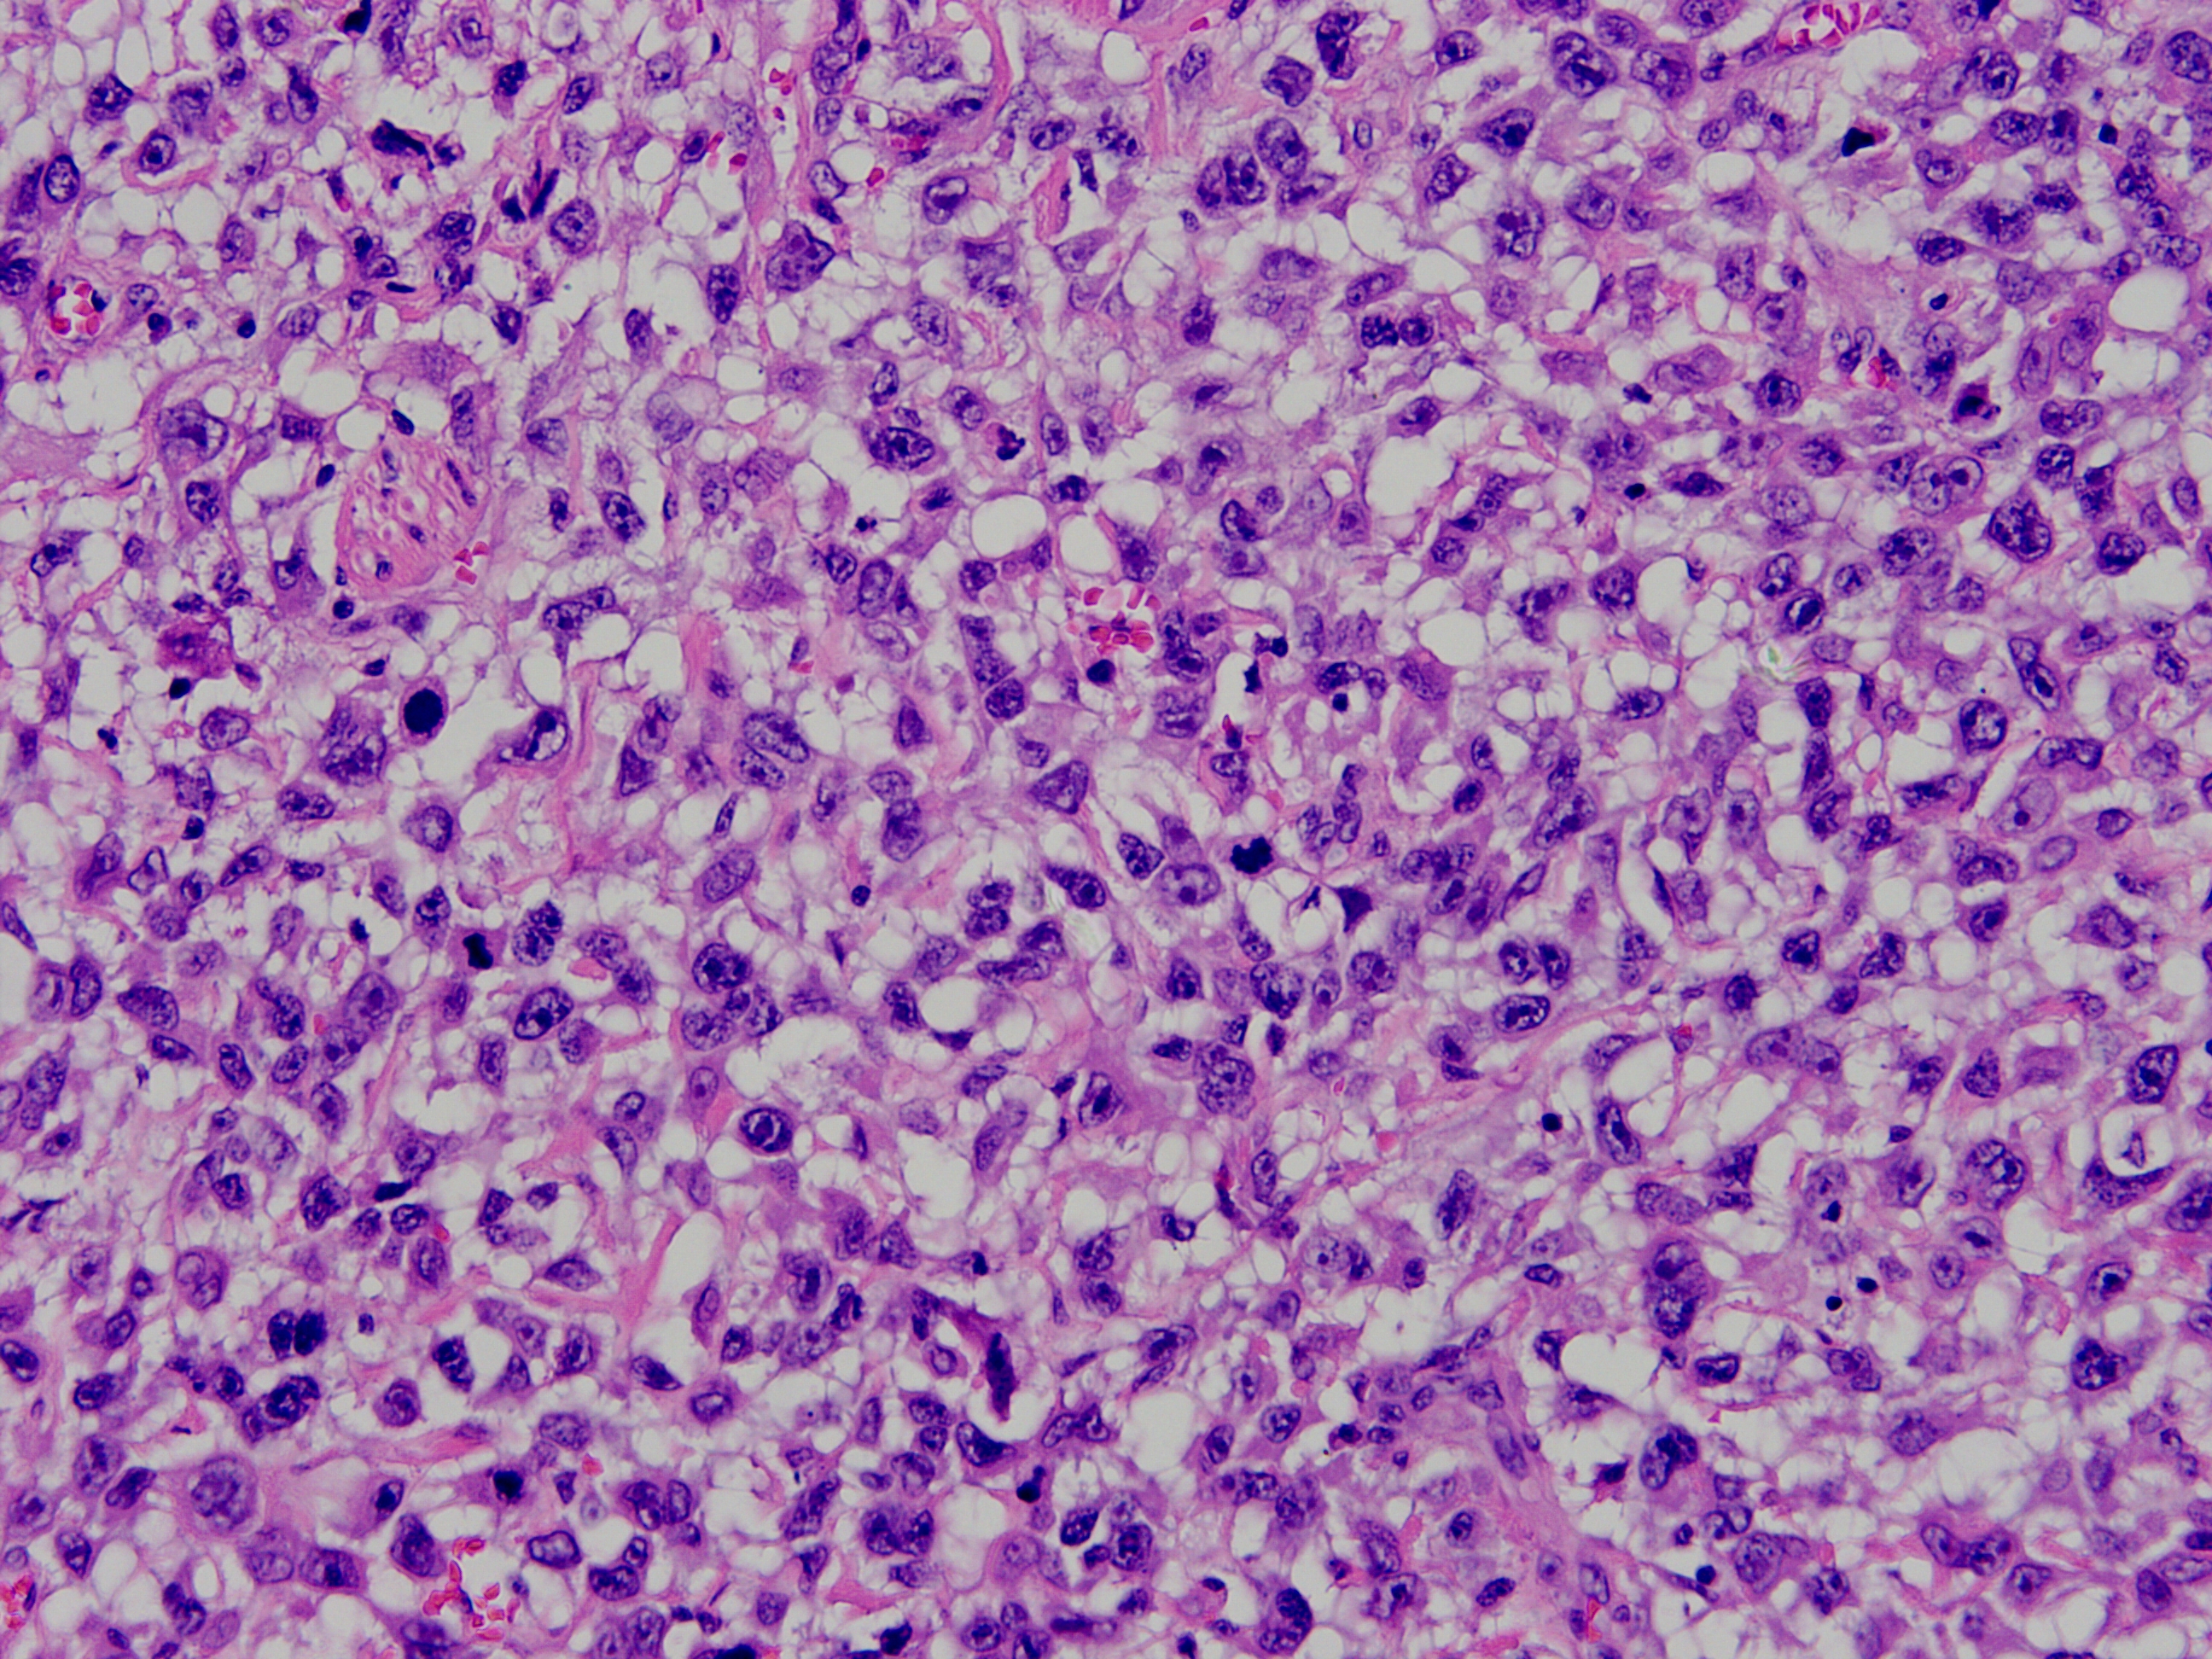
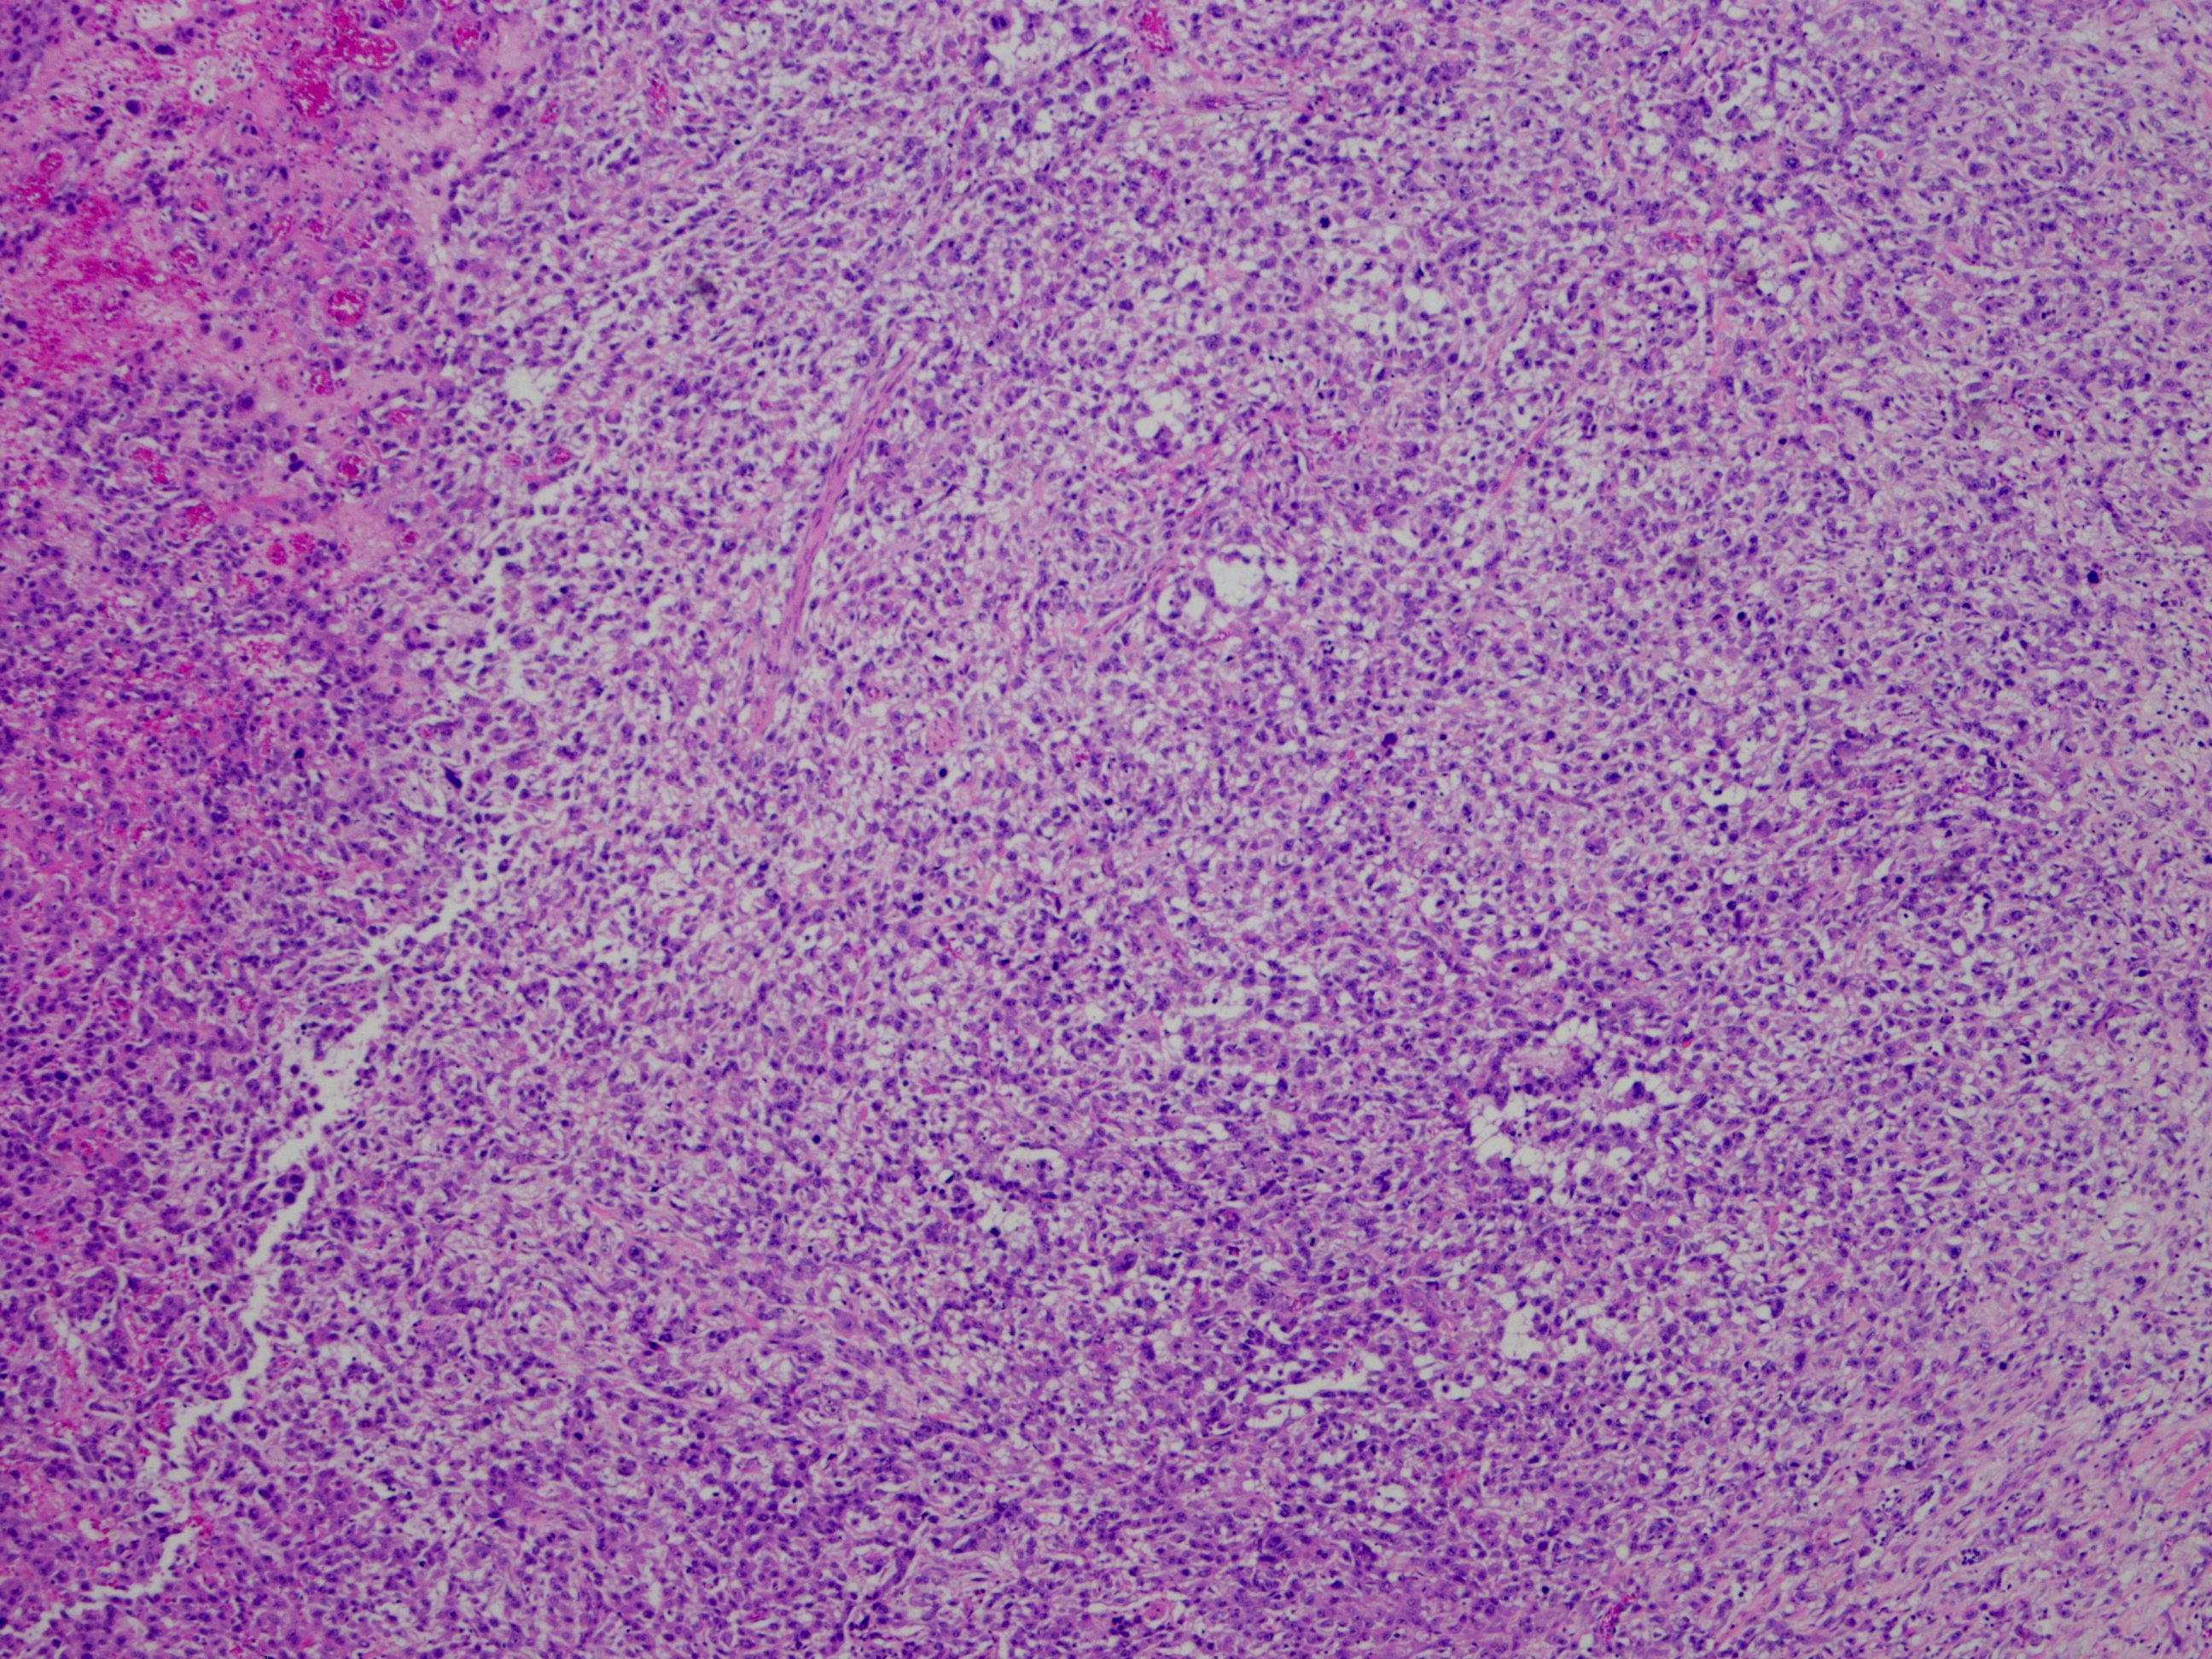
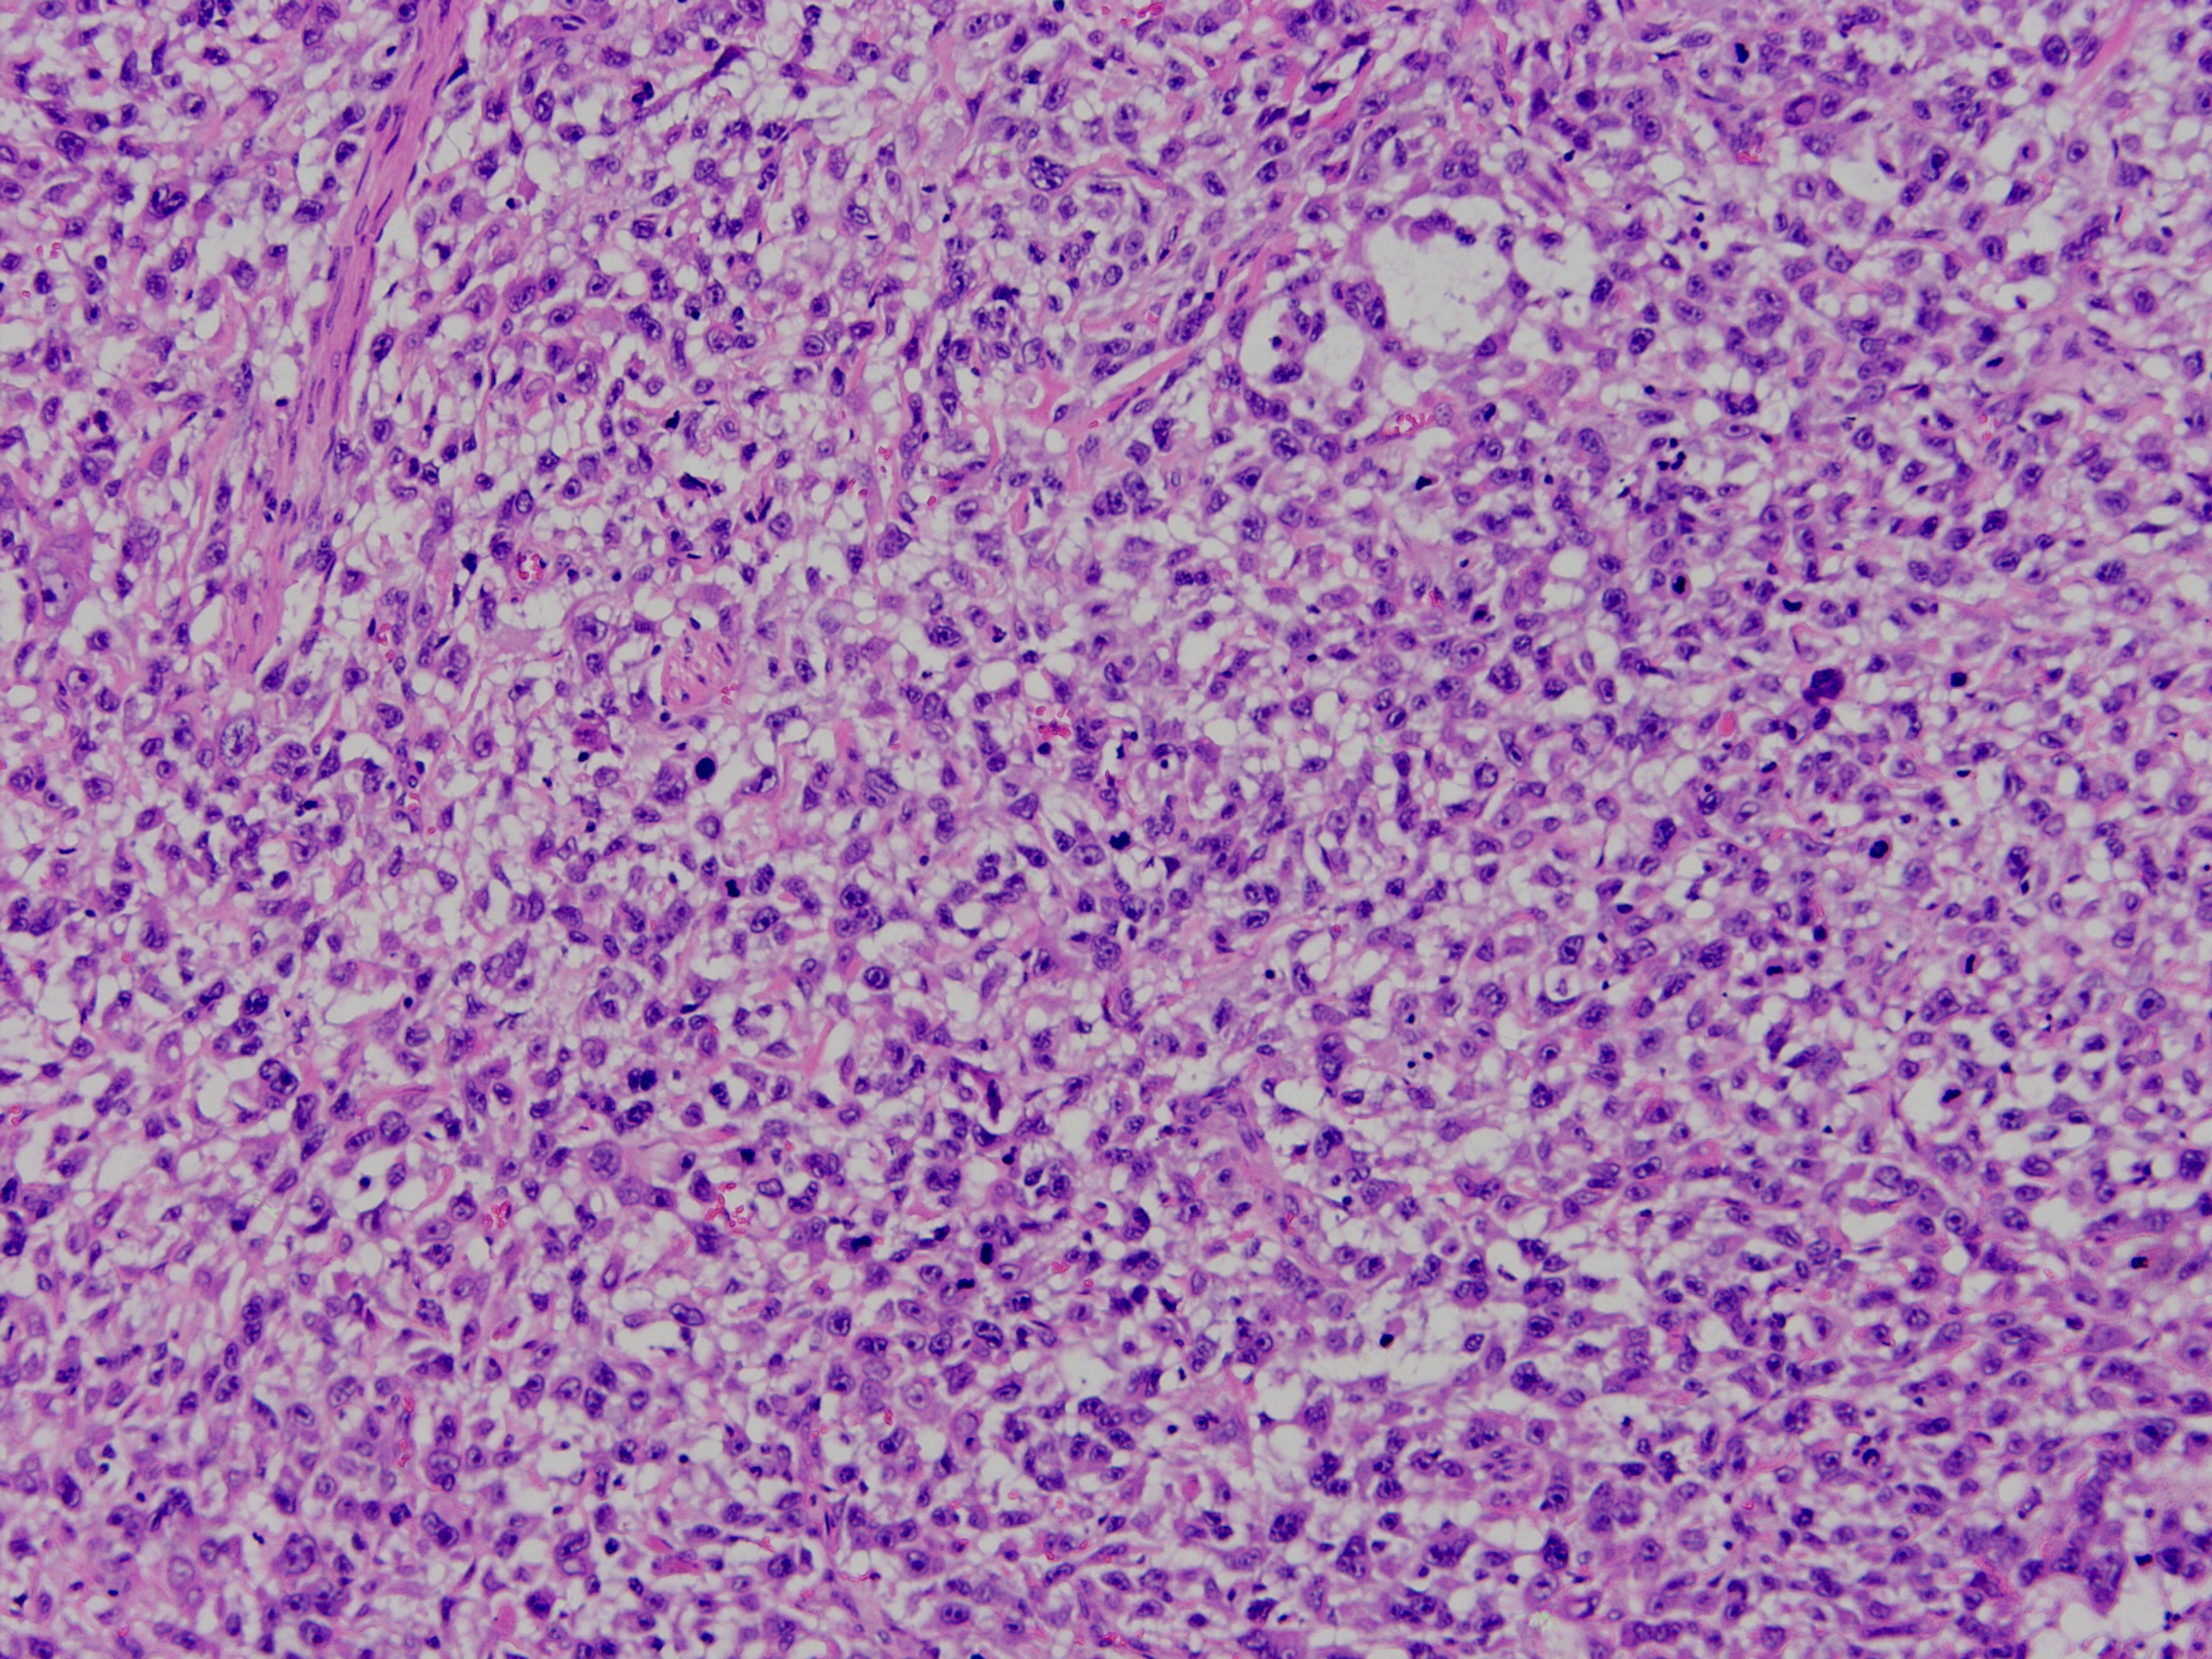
H&E-stained tissue from a patient who had surgery for a lesion of the buccal mucosa. The photos show the tumor core using 20x, 4x and 10x objectives, in that order.
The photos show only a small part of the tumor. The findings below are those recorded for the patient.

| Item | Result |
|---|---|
| Diagnosis | squamous cell carcinoma |
| Histologic grade | moderately differentiated |
| Vascular invasion | not recorded |
| Perineural invasion (PNI) | not recorded |
| Lymph node metastasis | not recorded |
| Surgical margin | negative |